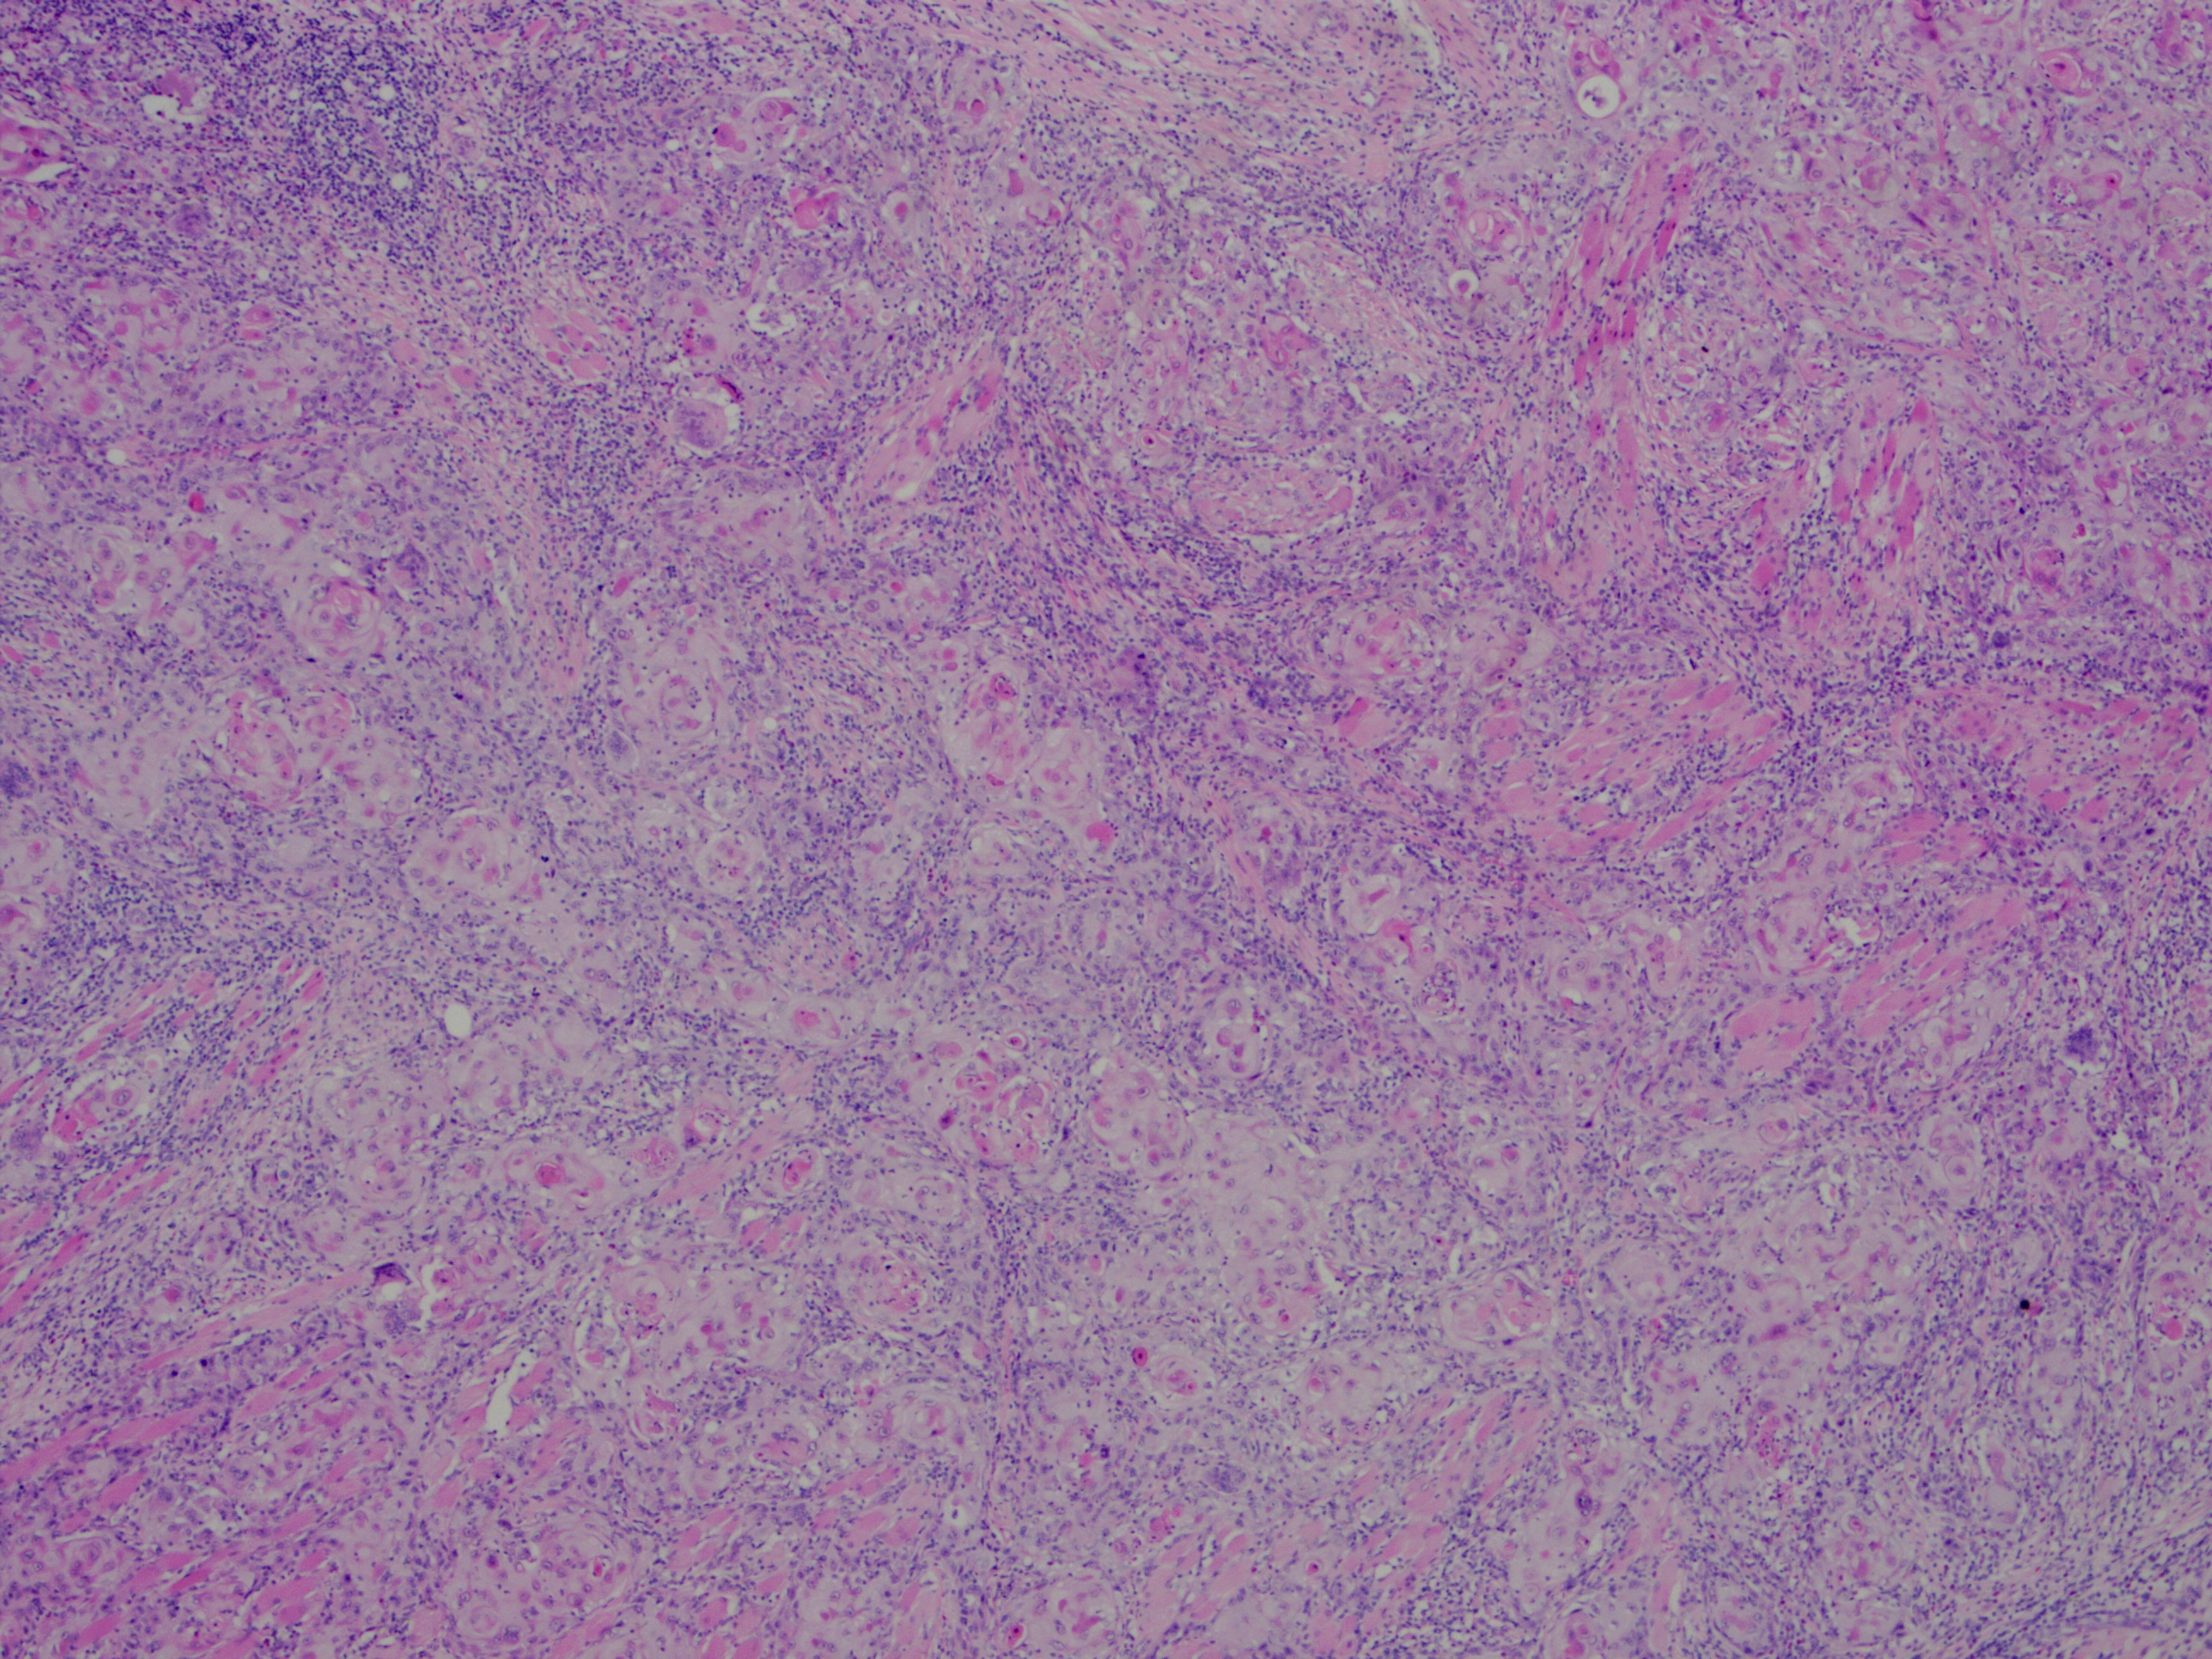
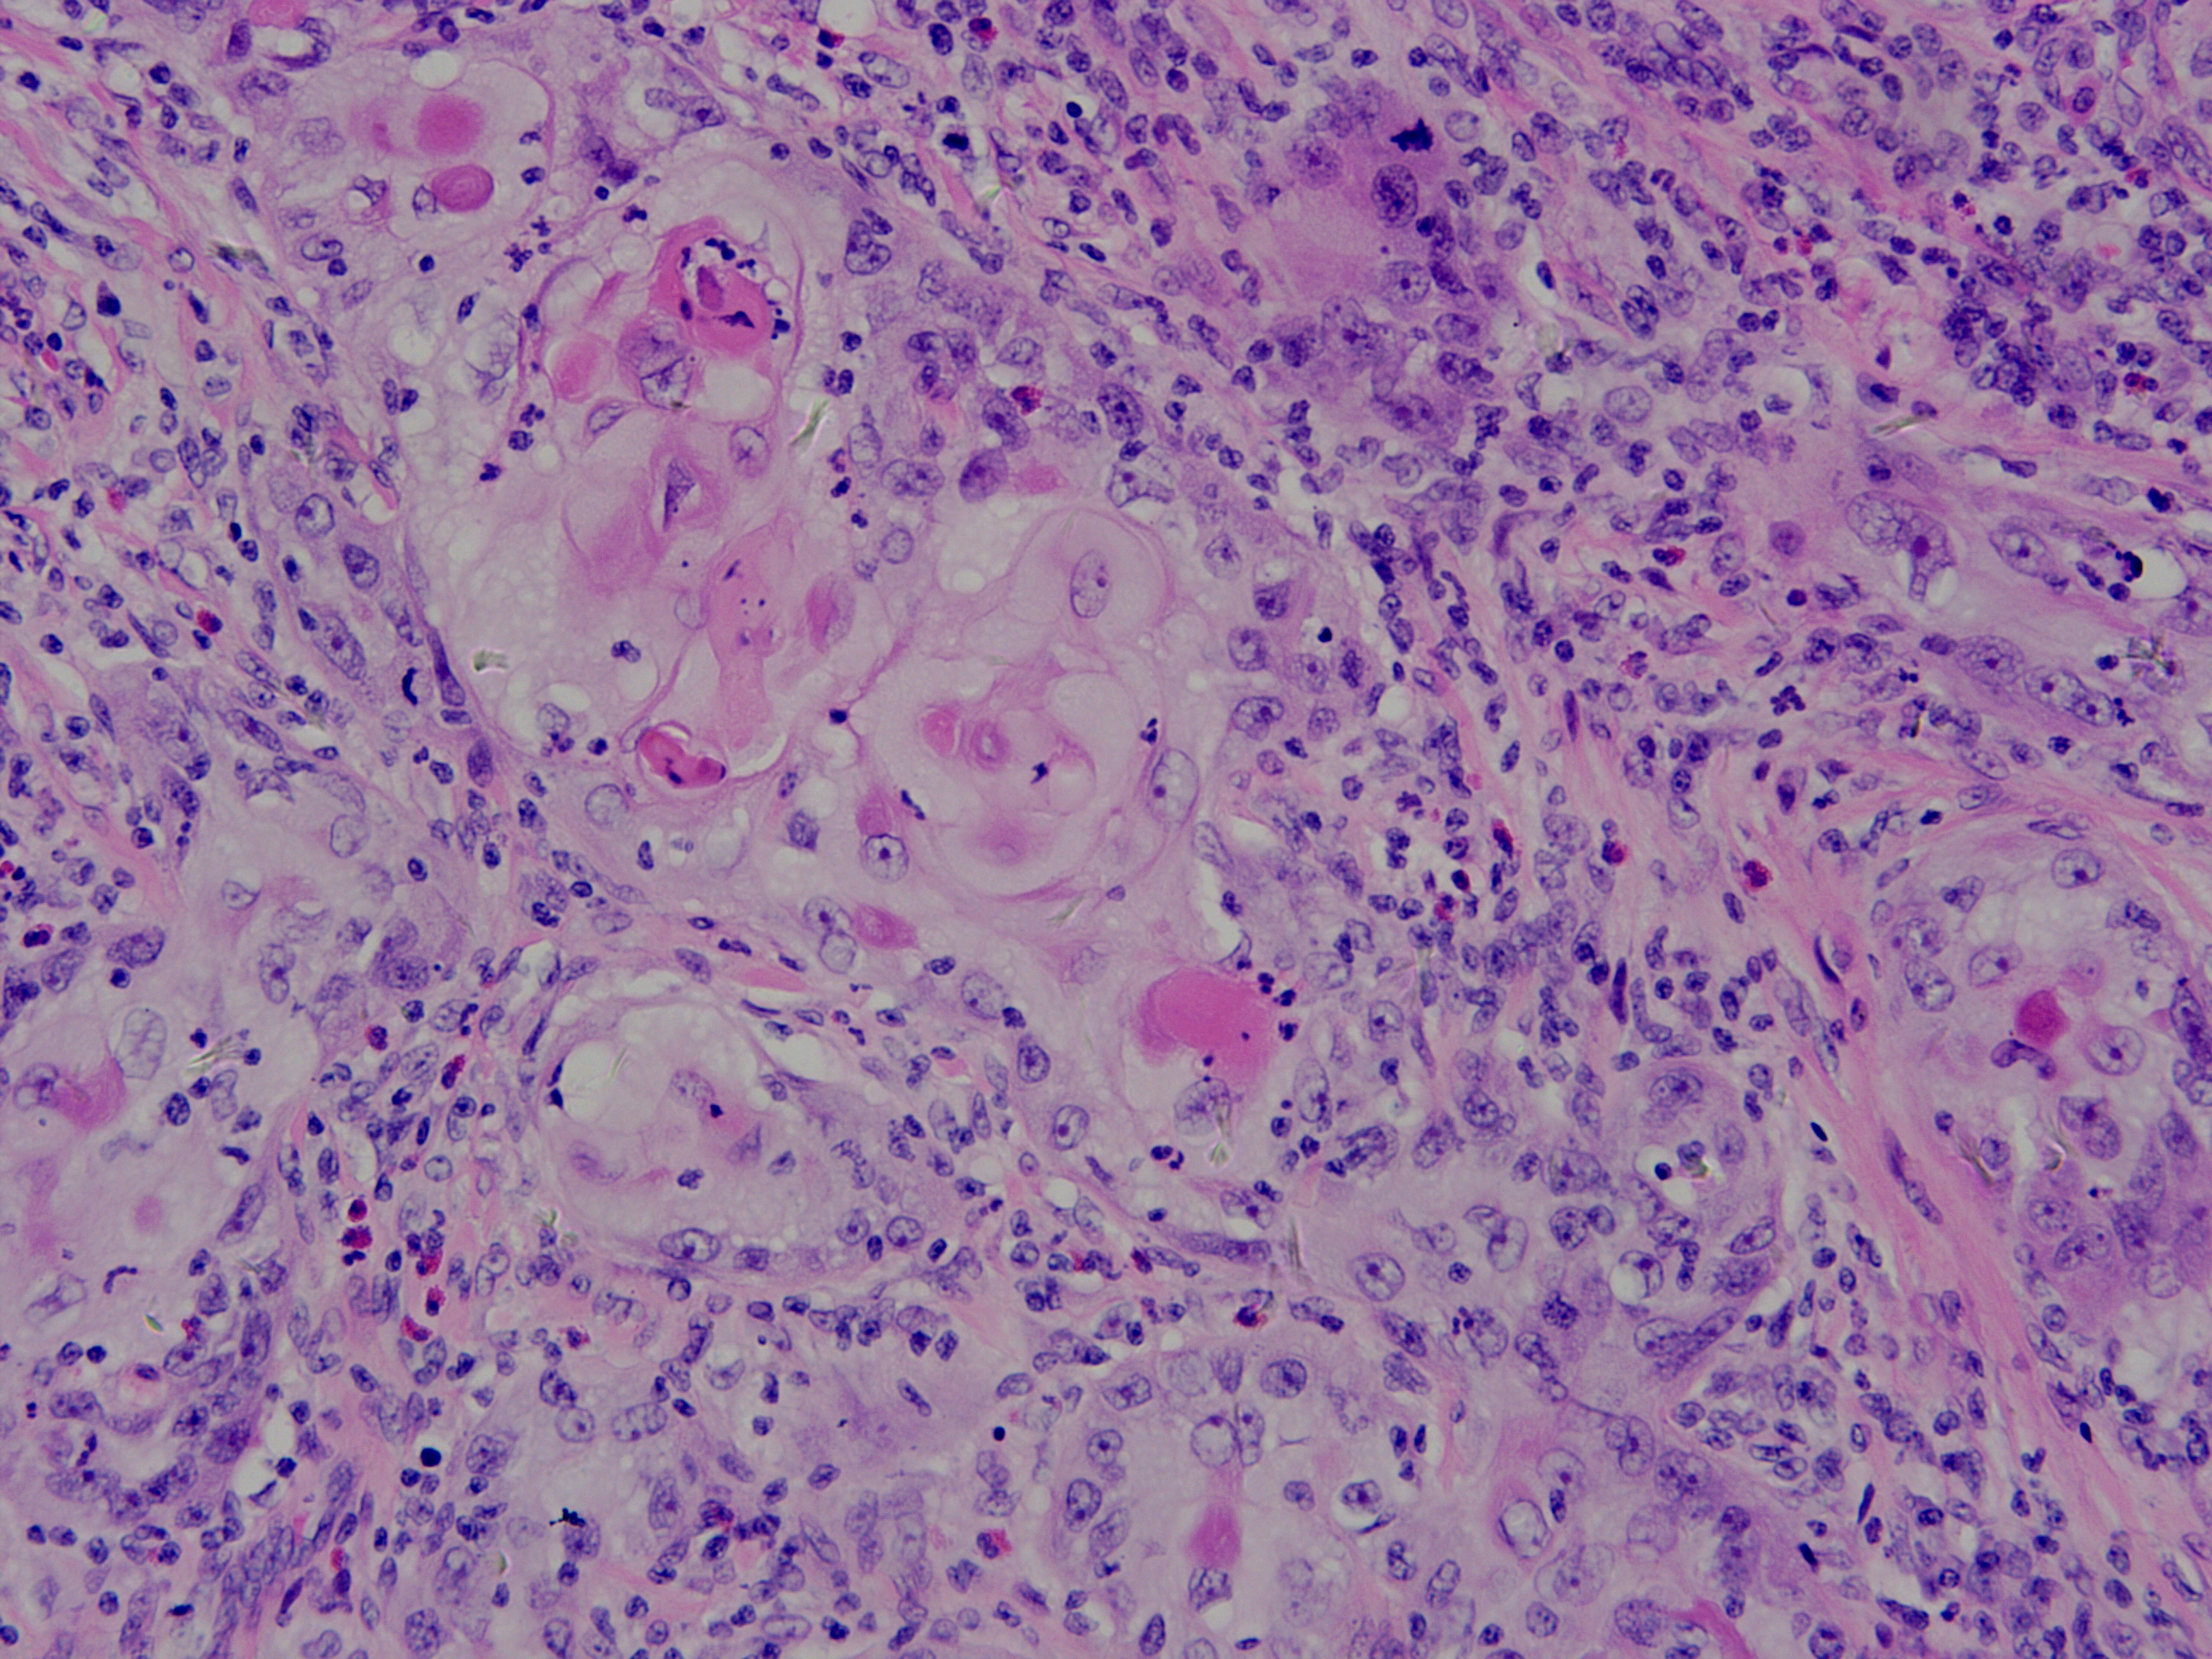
Paraffin section from the tongue, H&E: two microscope photos from the tumor.
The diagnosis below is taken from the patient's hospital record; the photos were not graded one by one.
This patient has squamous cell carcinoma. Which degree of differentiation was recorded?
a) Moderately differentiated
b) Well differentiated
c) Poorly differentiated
Well differentiated (option b).